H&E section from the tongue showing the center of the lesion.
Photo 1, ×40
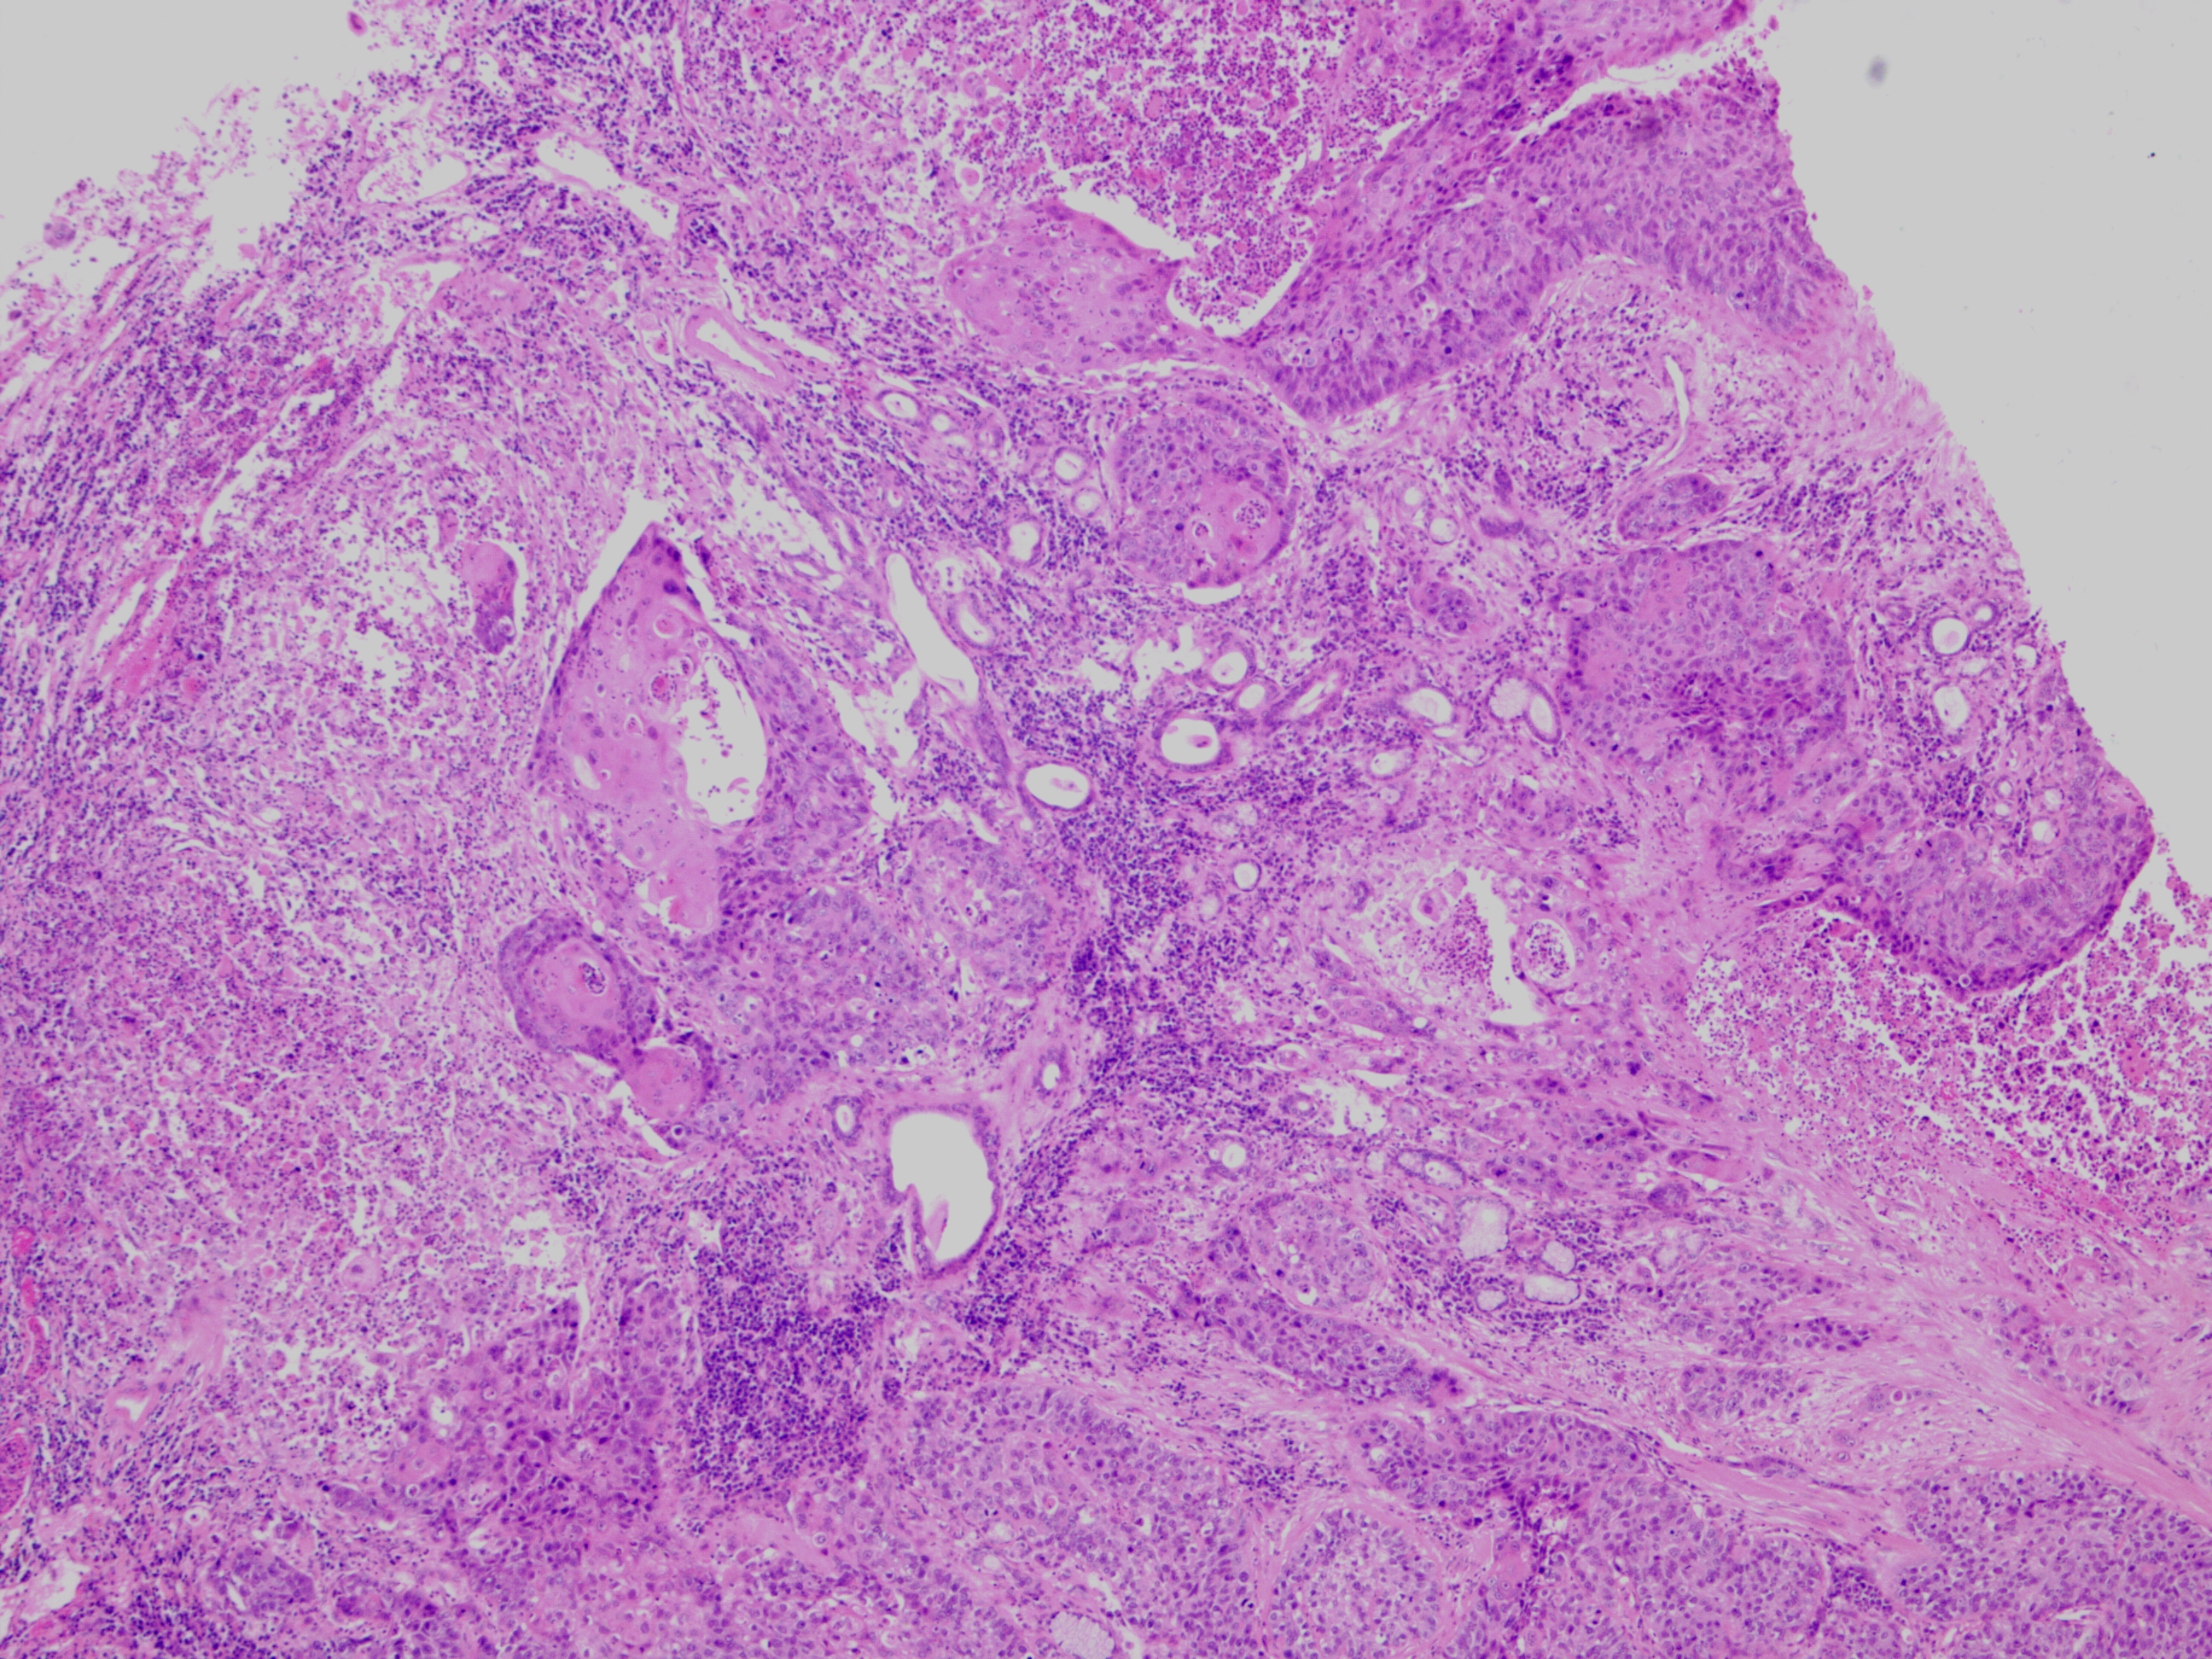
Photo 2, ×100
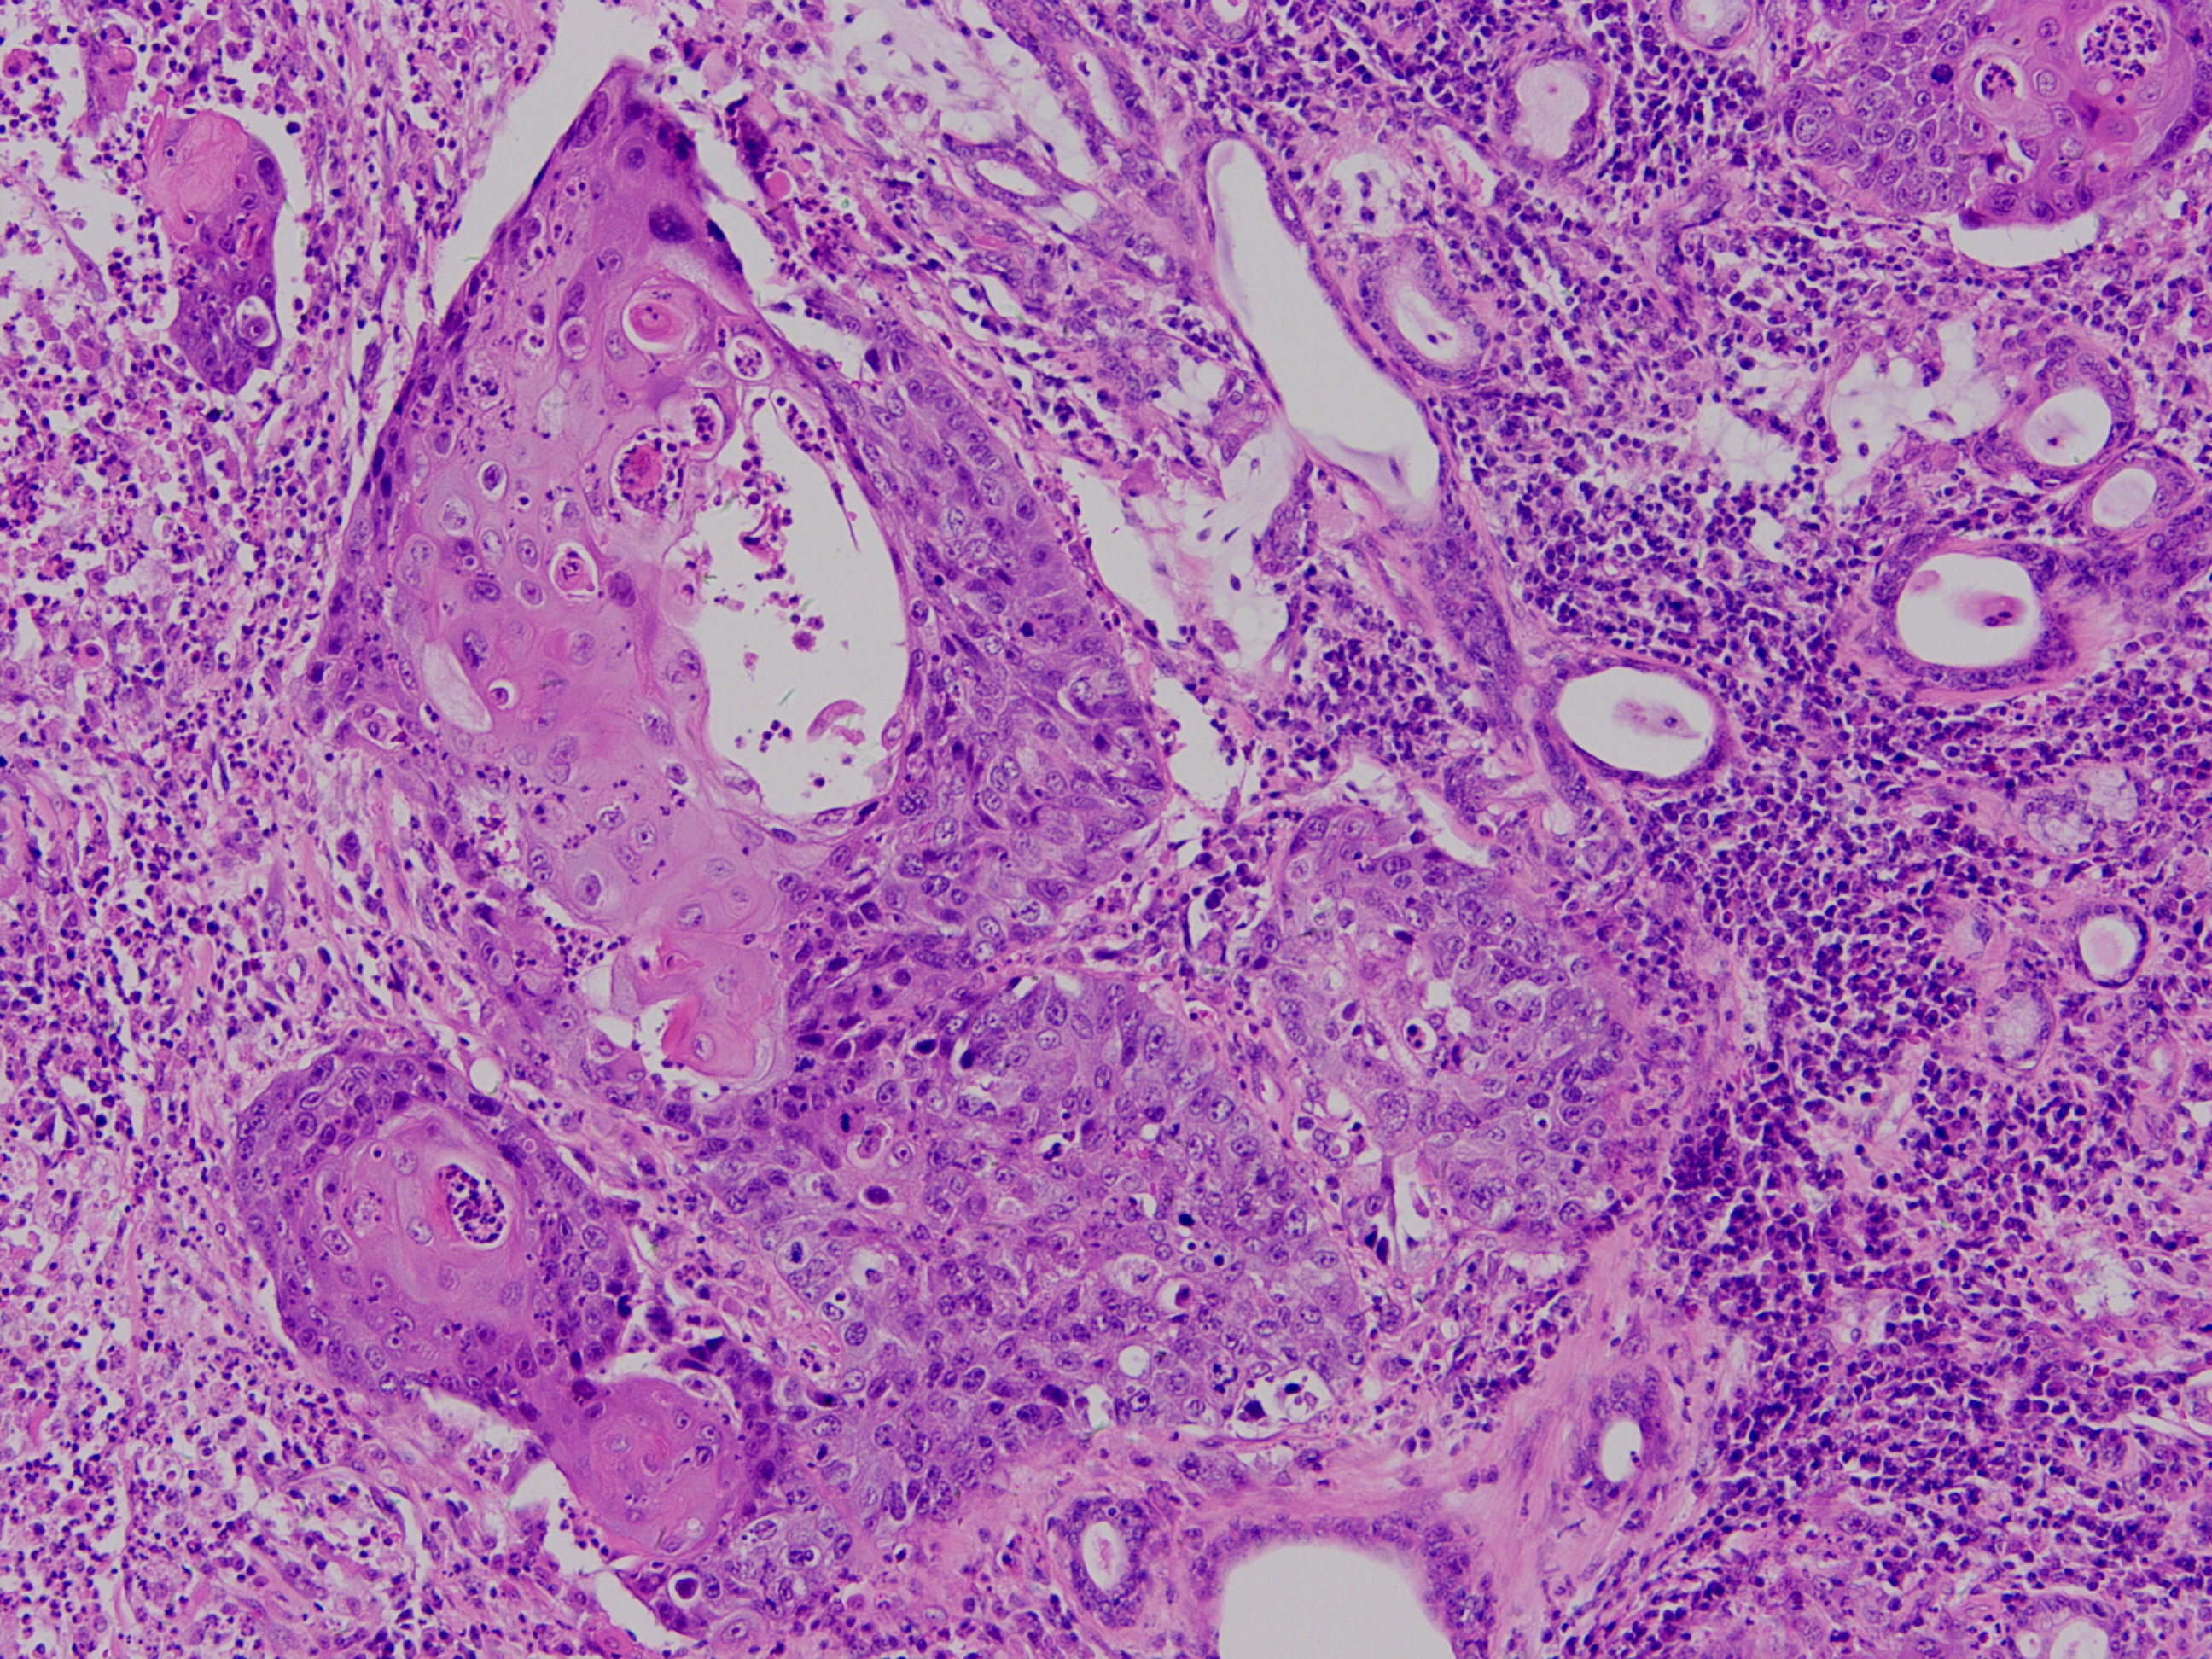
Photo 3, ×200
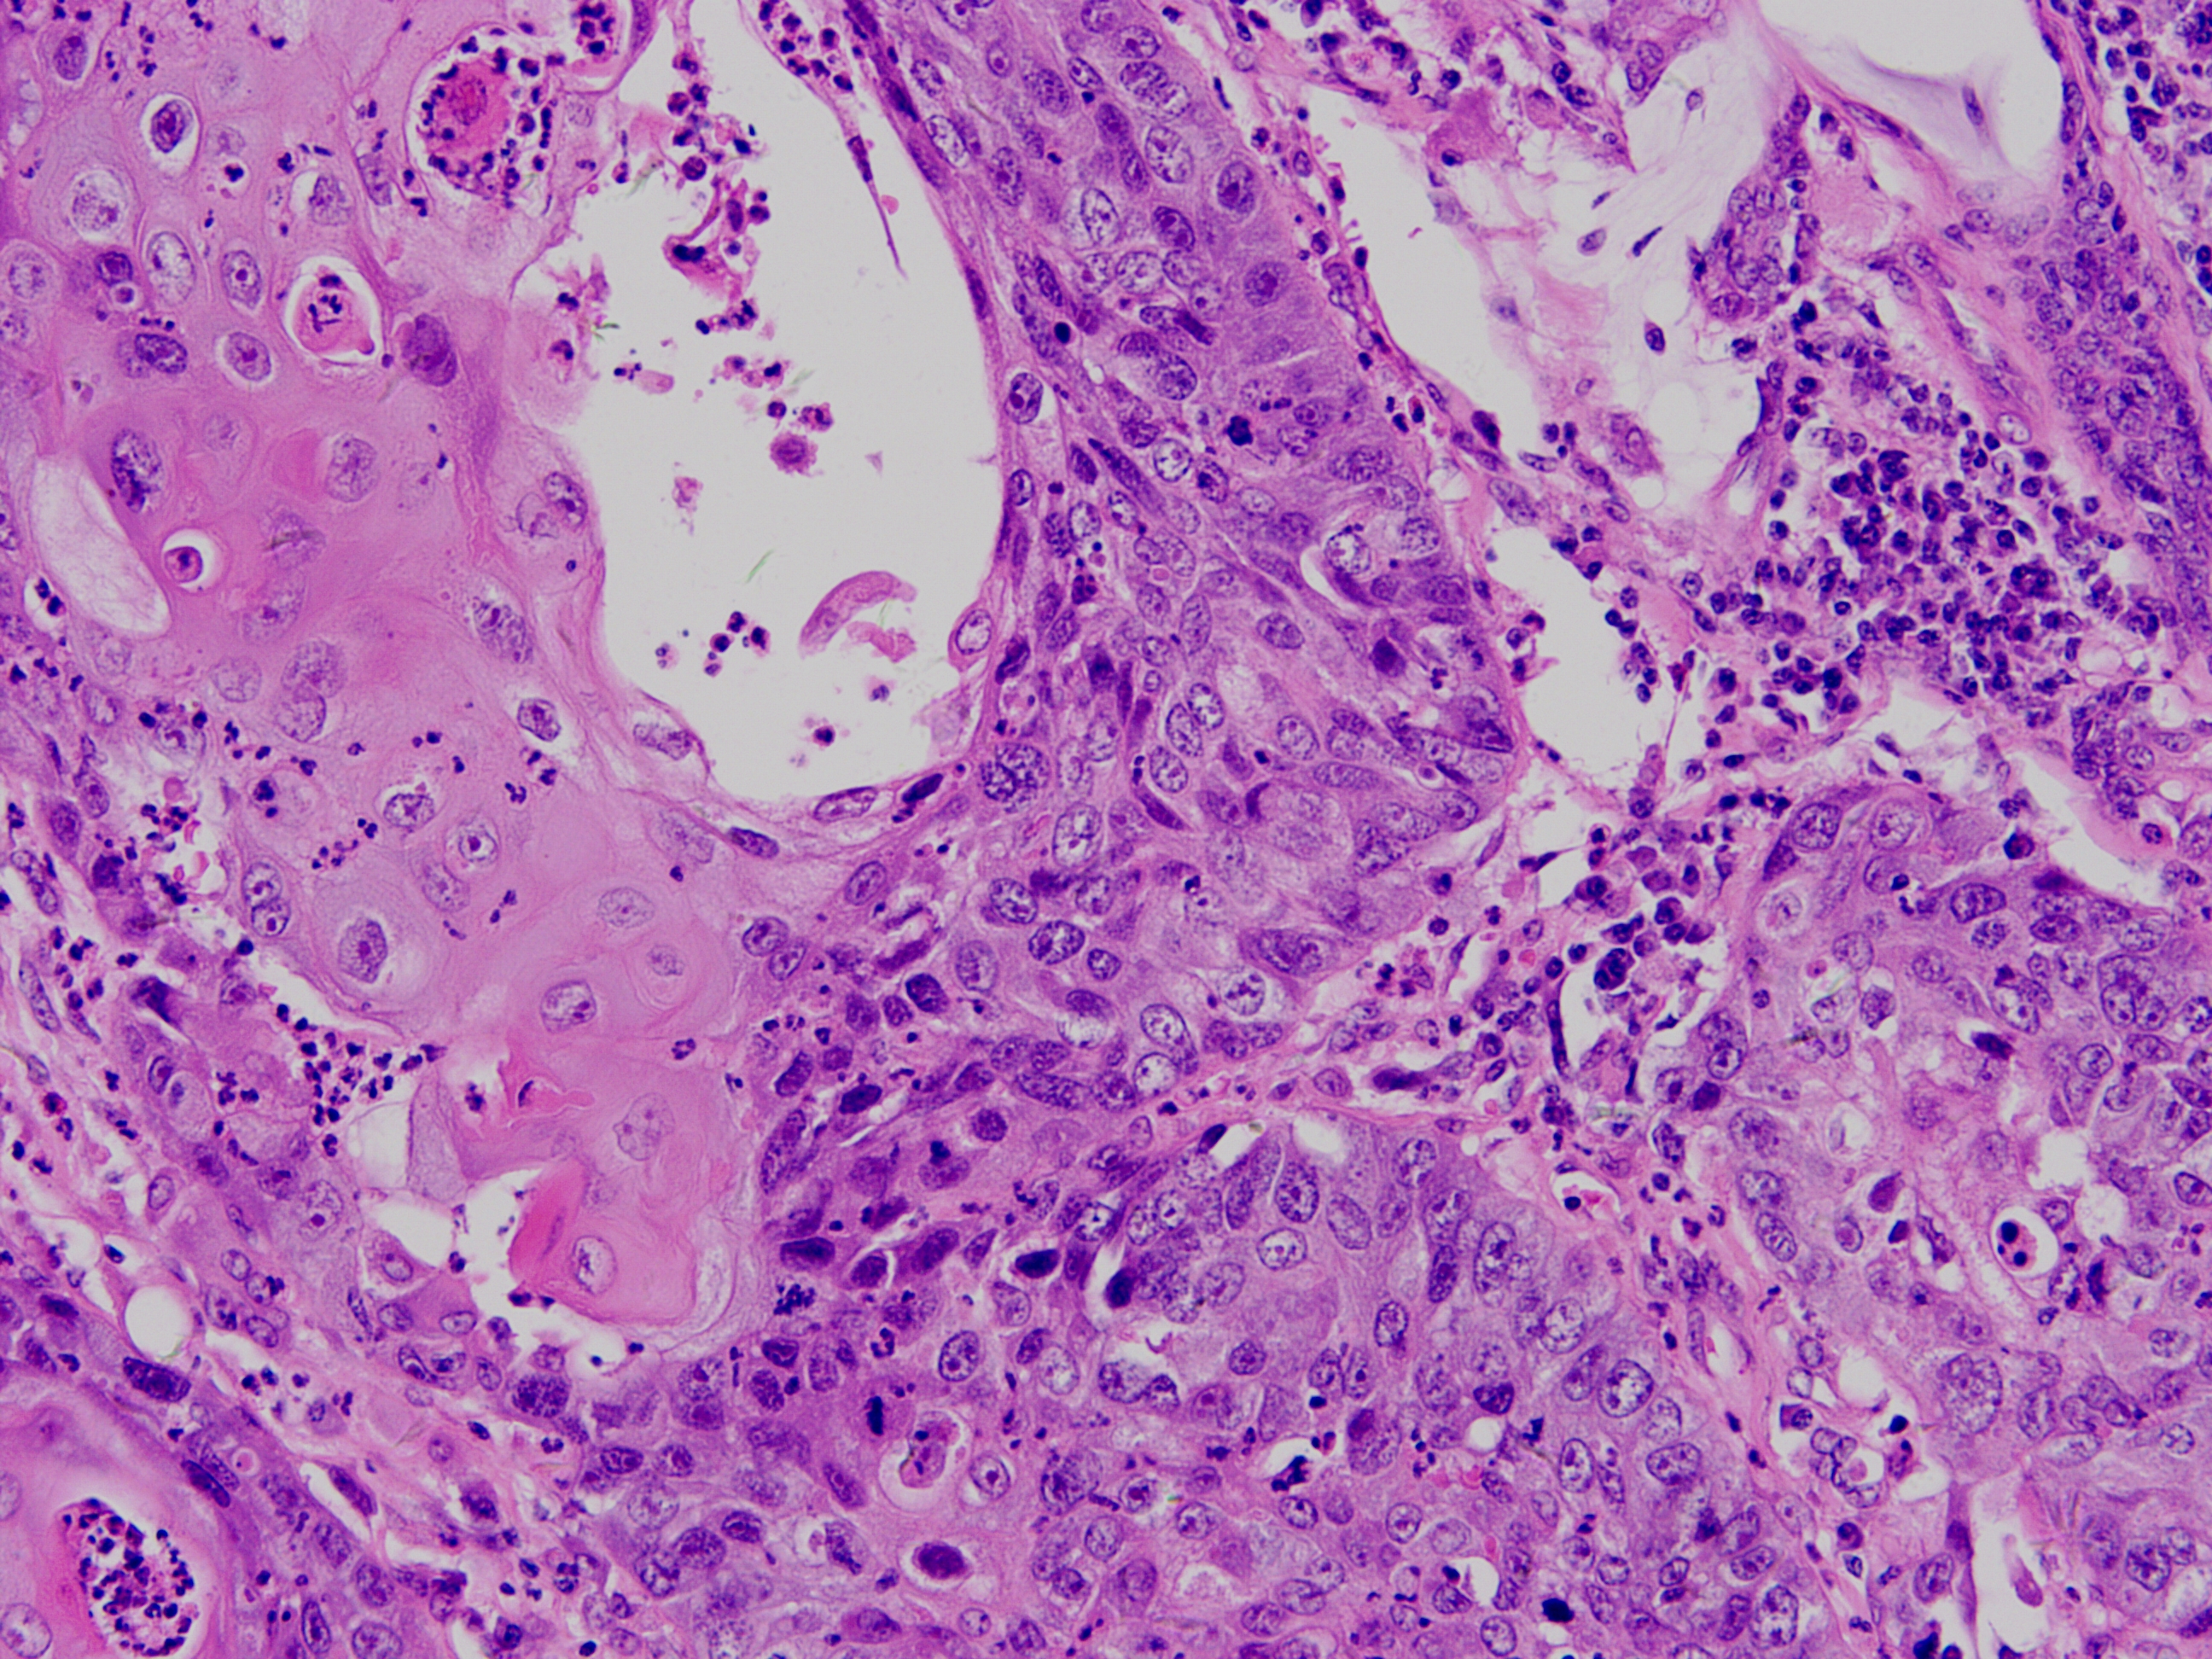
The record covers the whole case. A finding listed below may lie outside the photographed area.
The patient's tumor was reported as squamous cell carcinoma, moderately differentiated. Recorded findings include intravascular tumor emboli. No evidence of perineural invasion or regional lymph node metastasis is recorded. The surgical margin was clear of tumor.